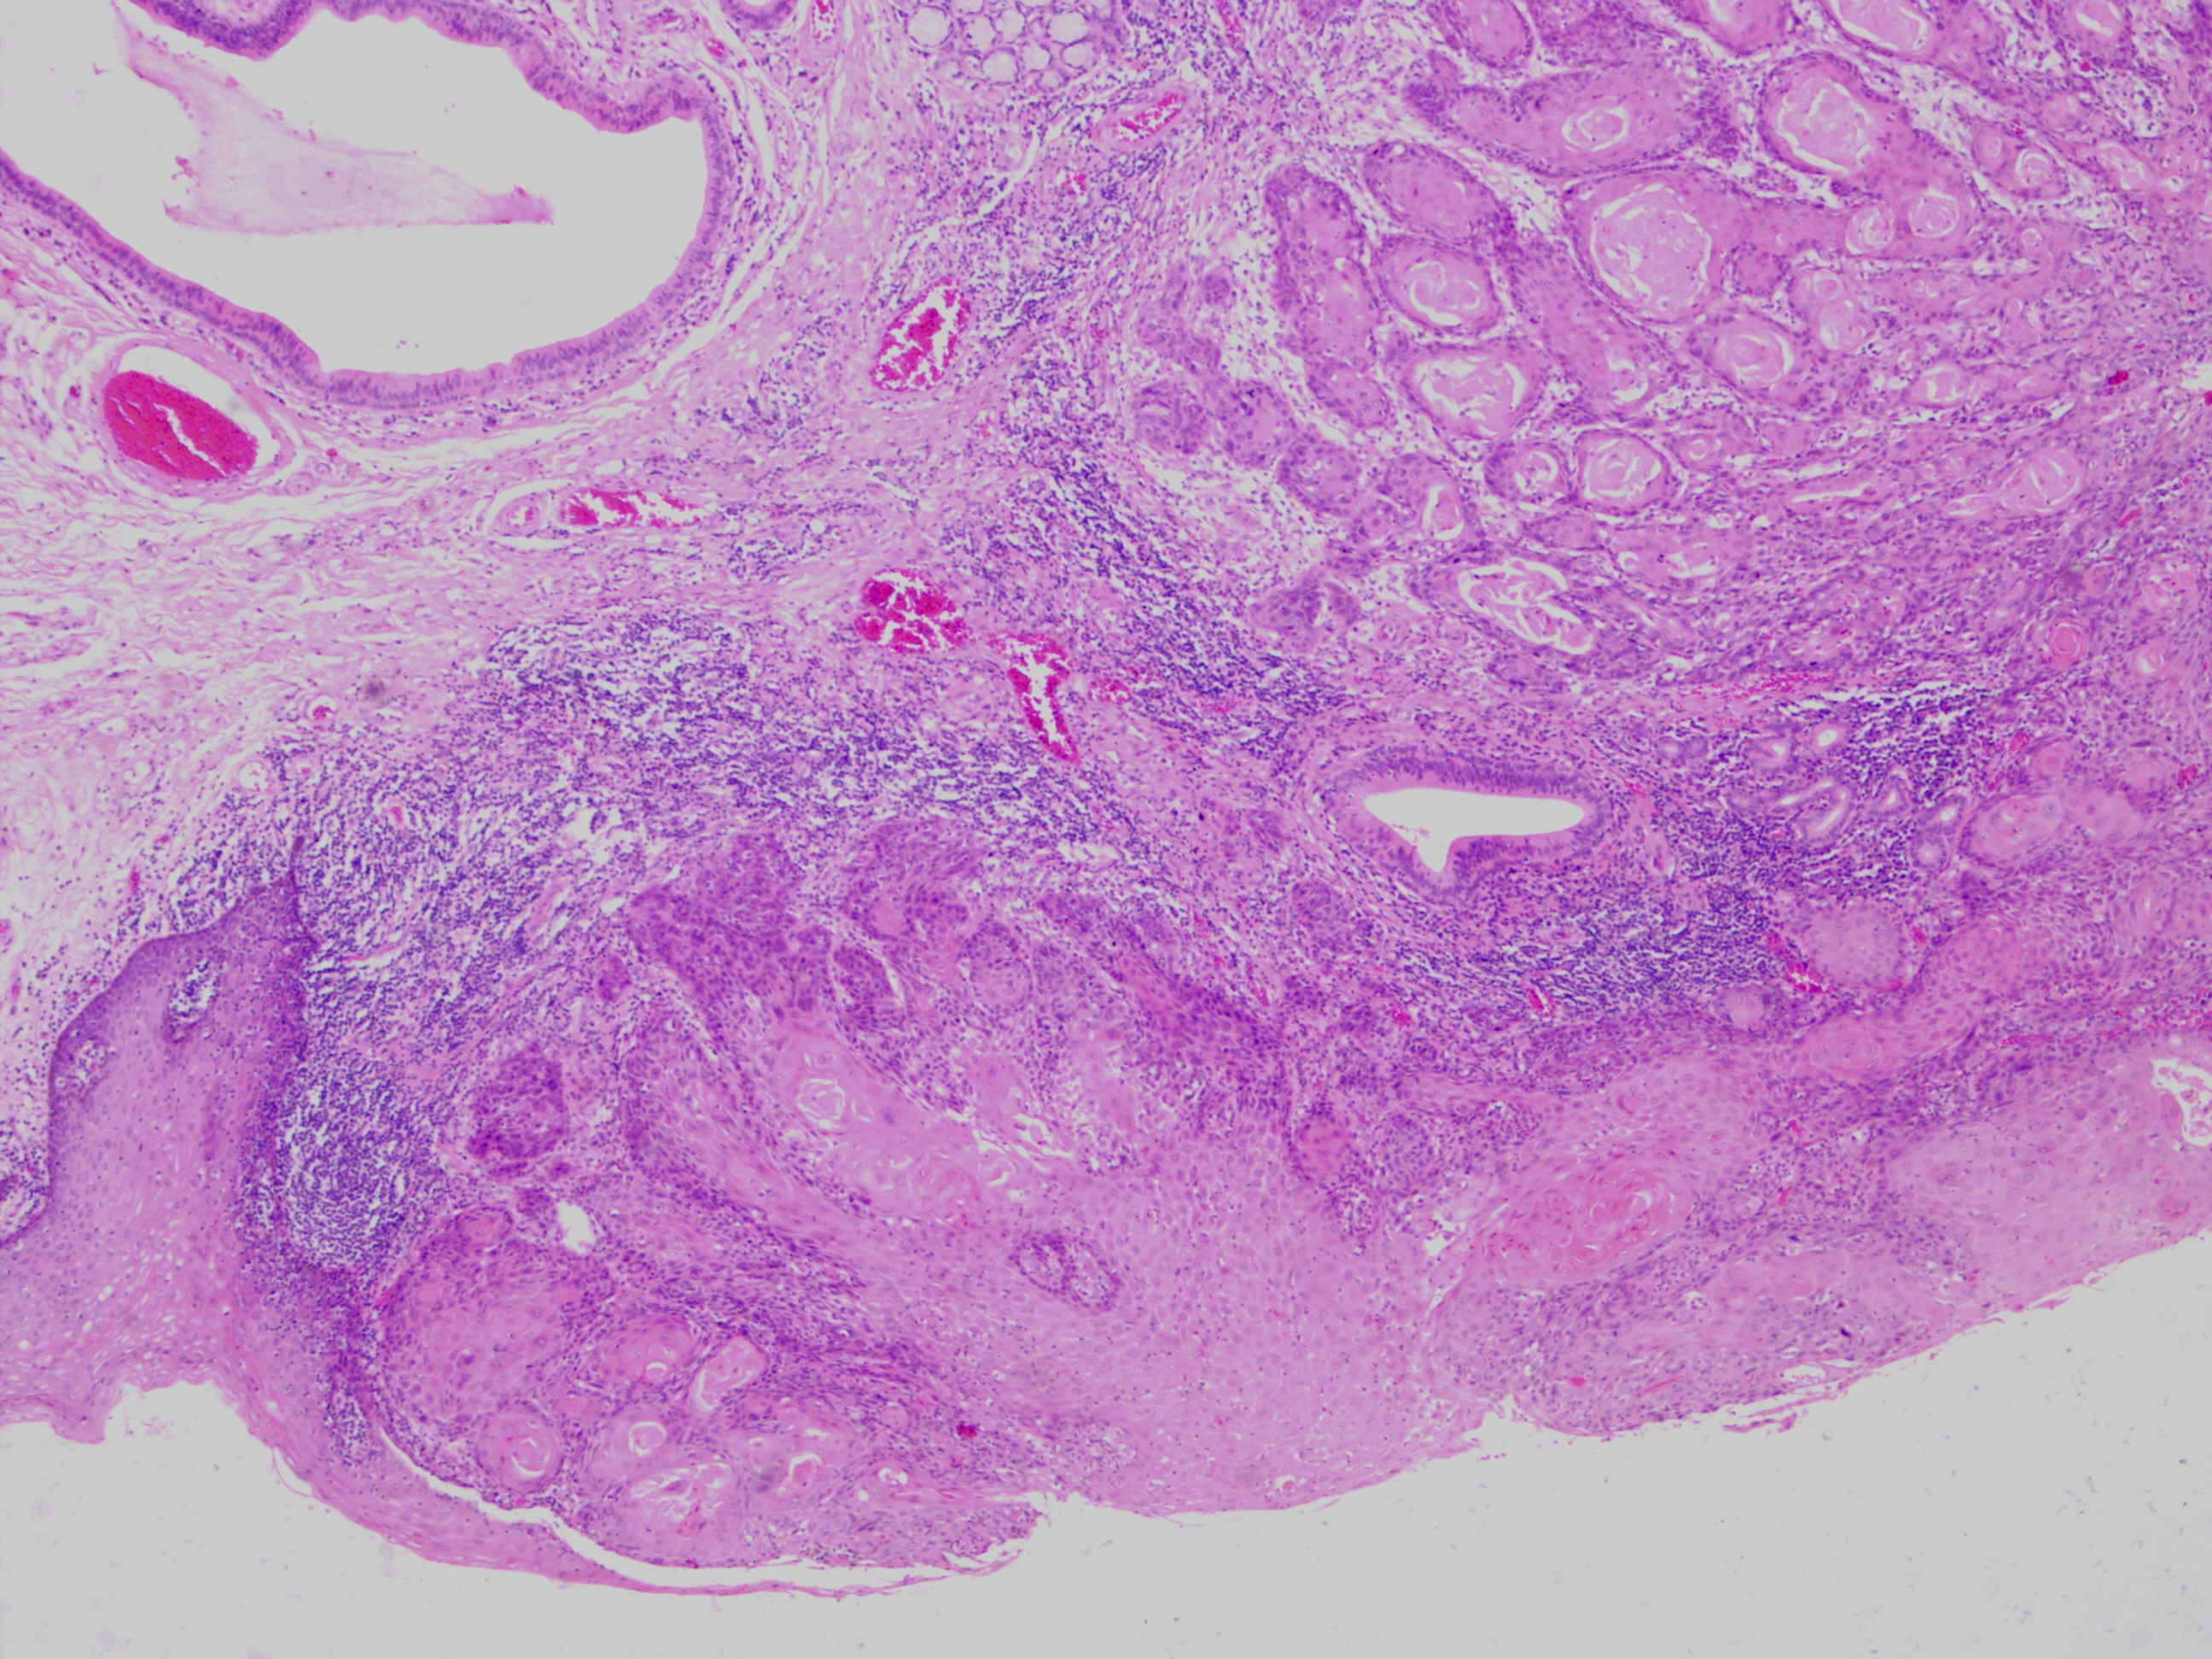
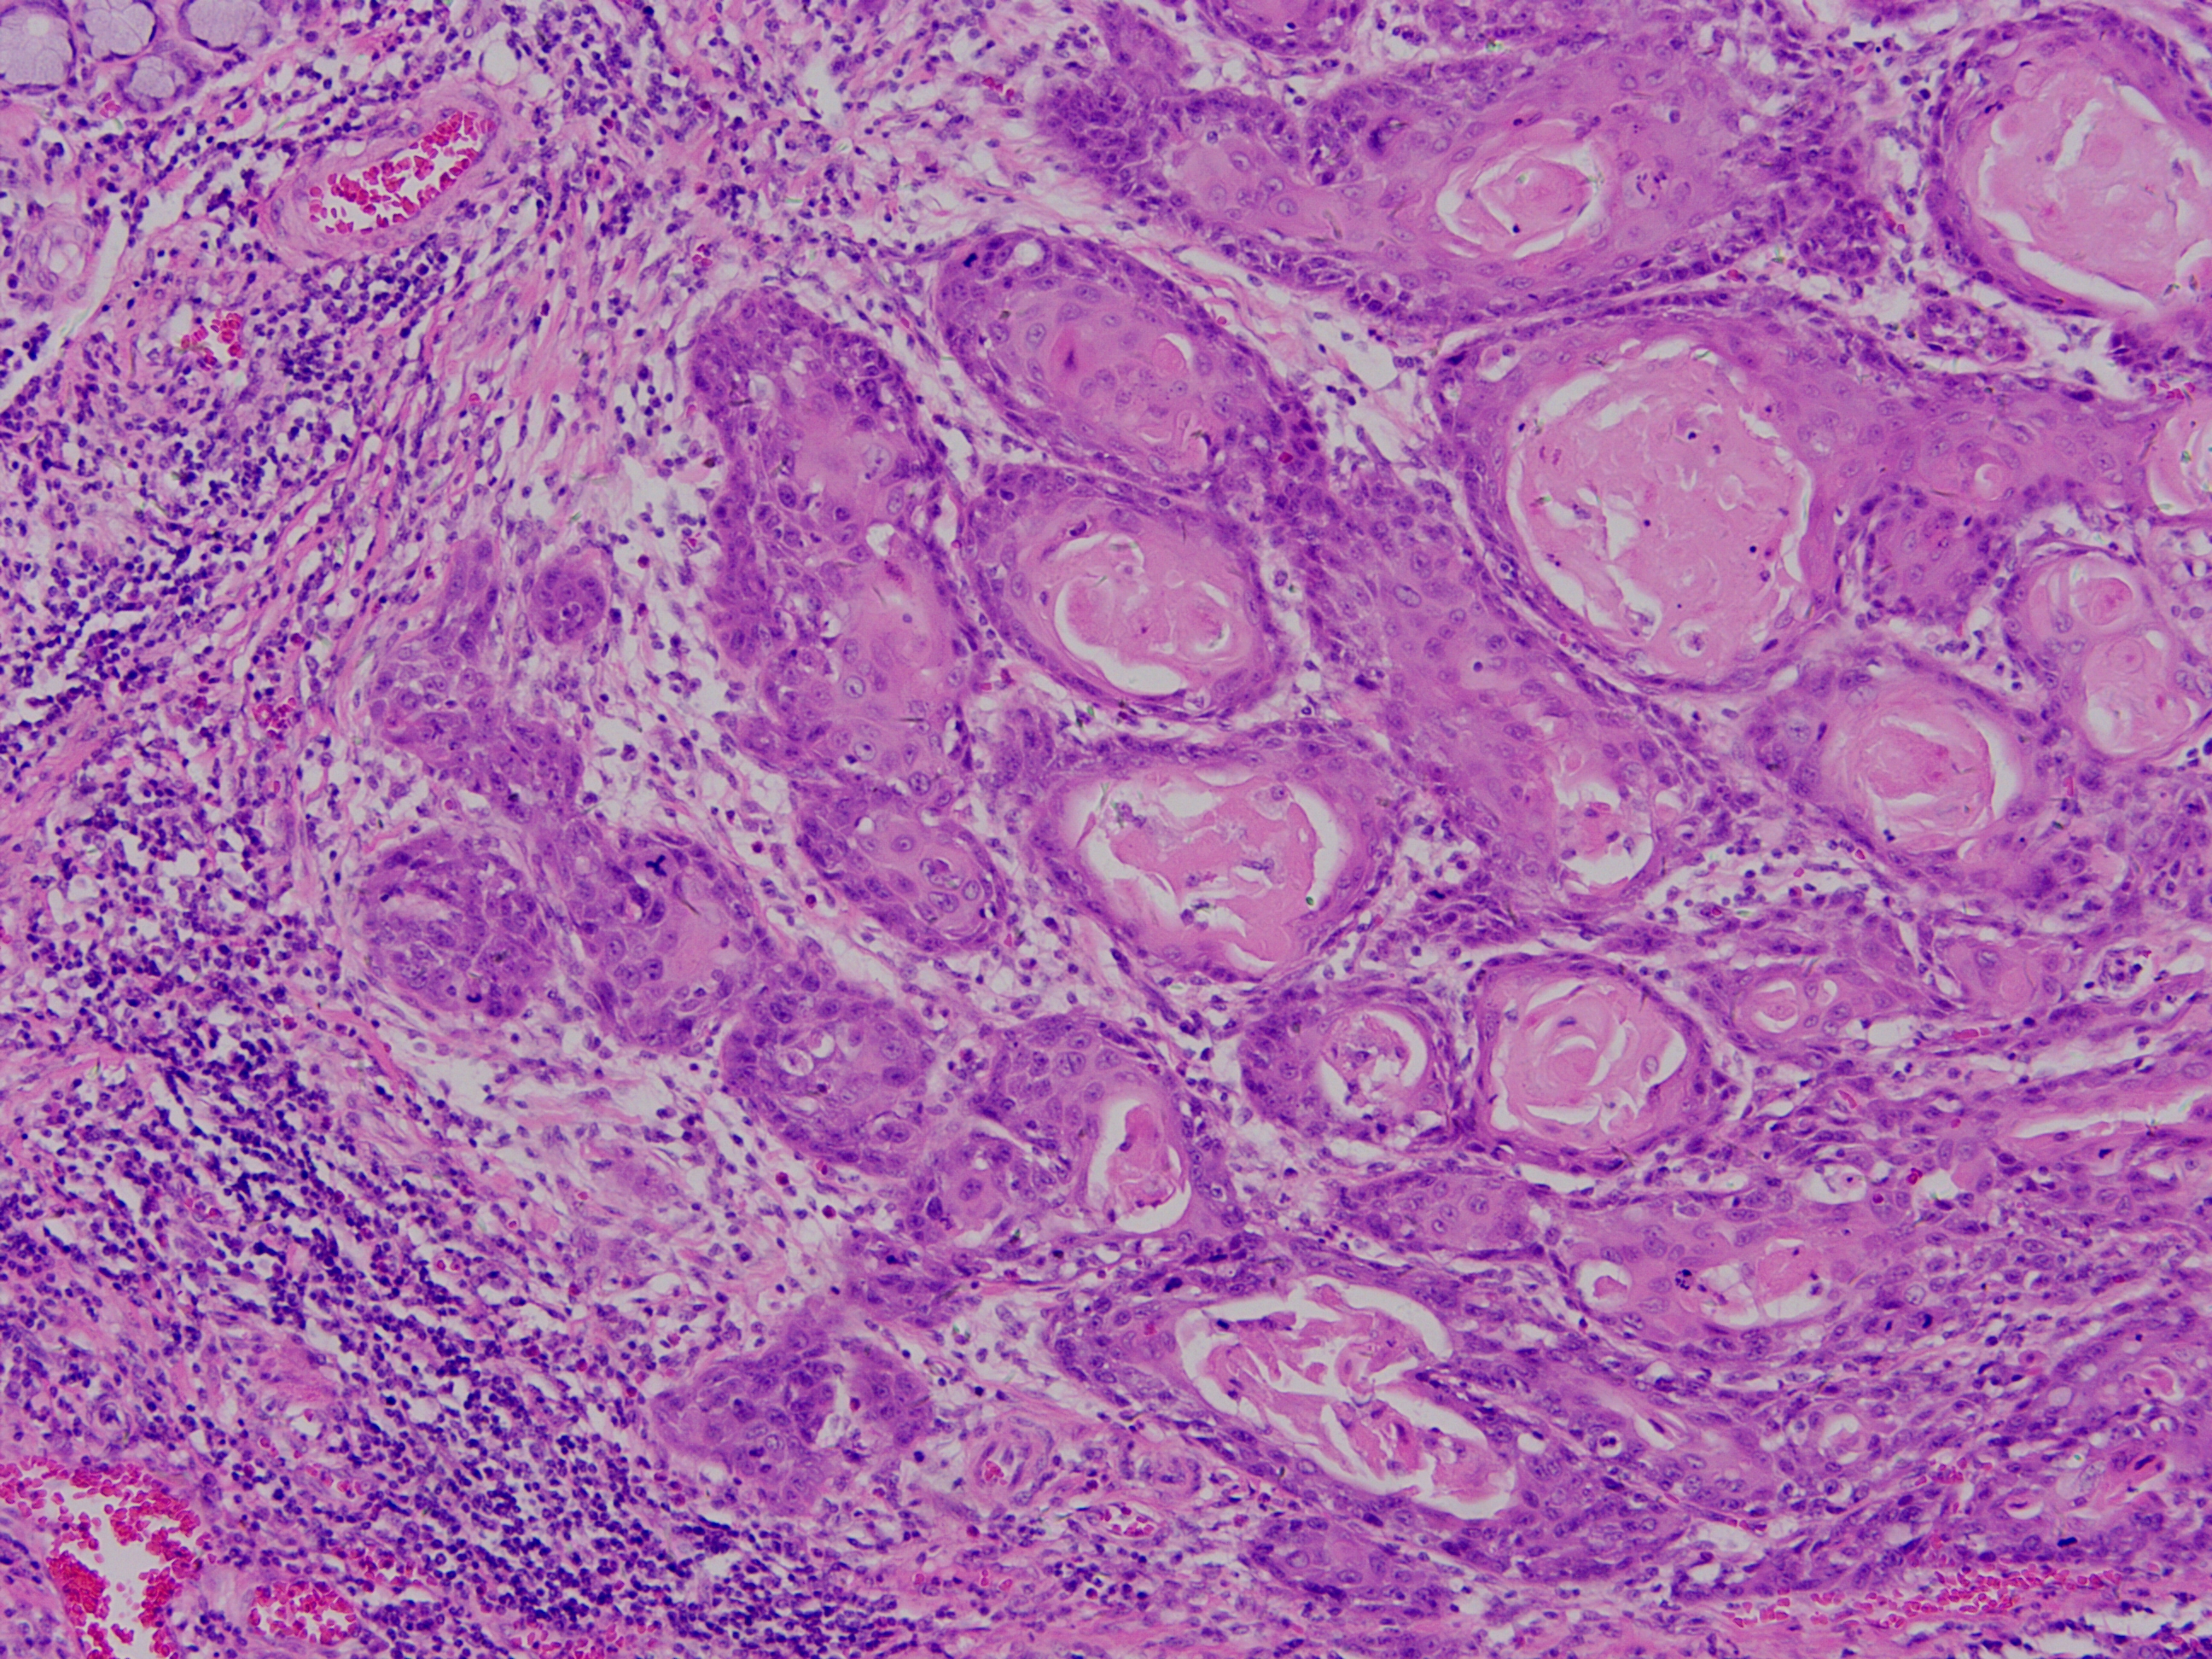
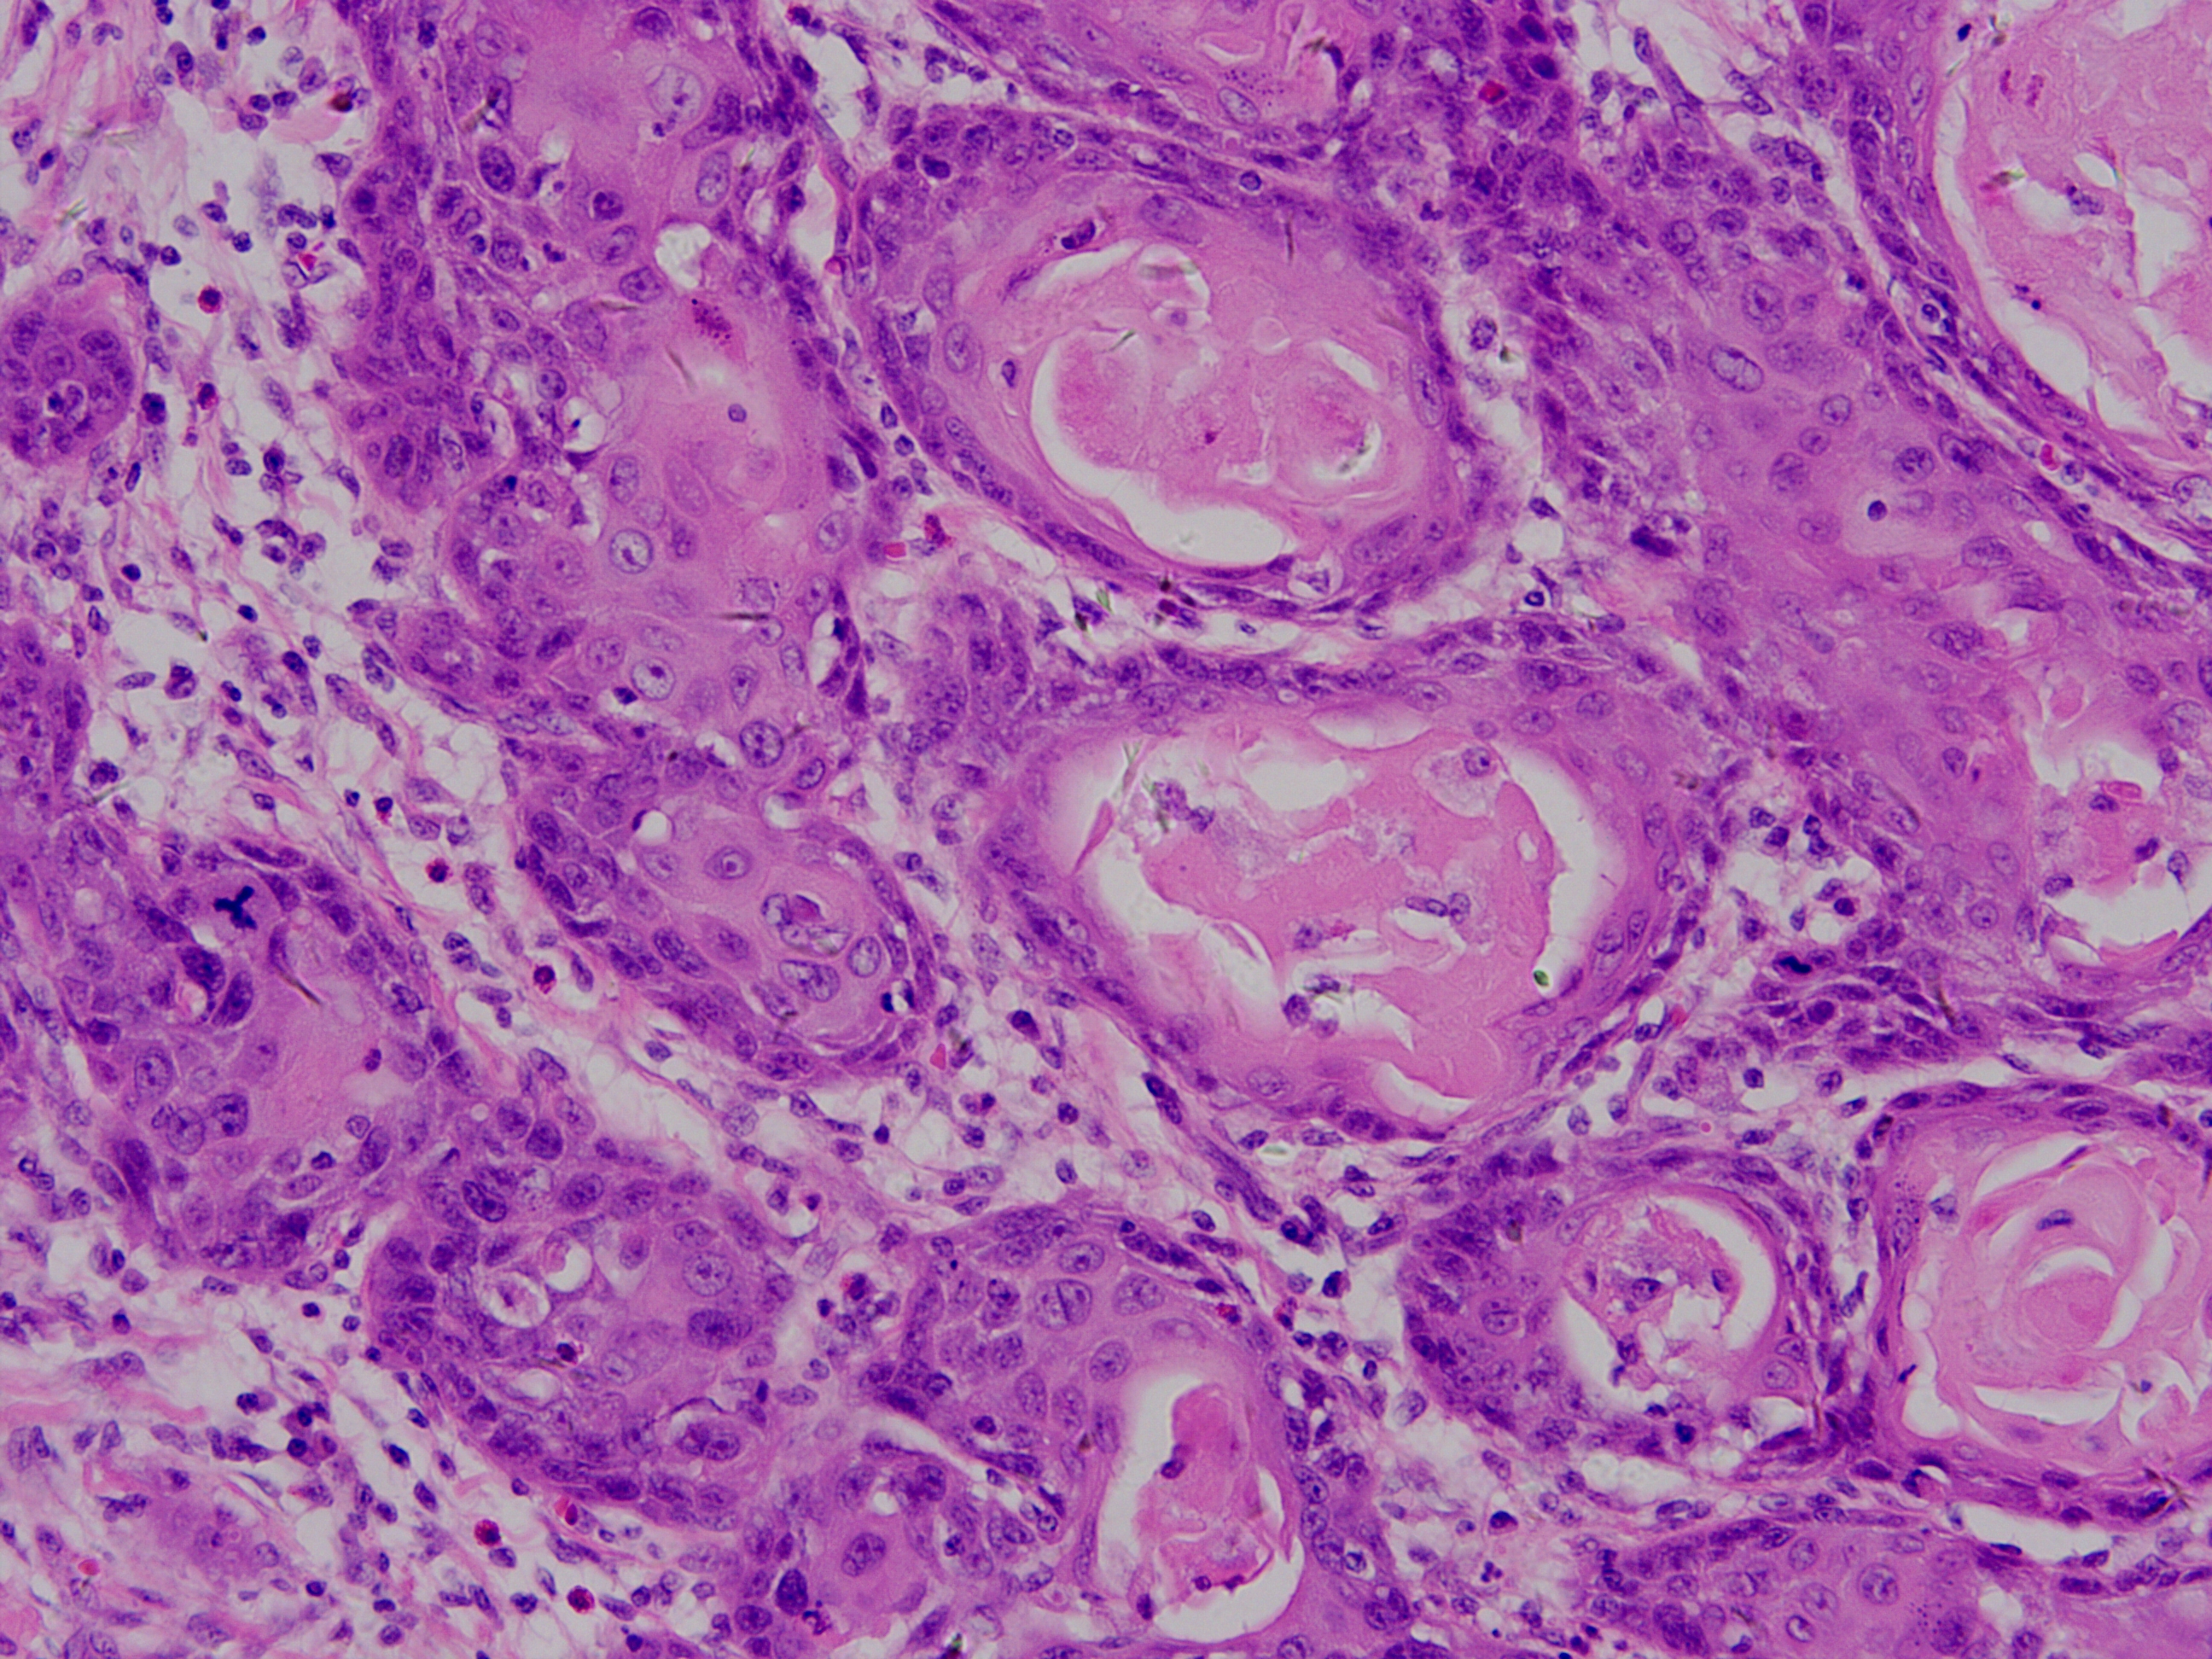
Histology of a lesion of the floor of the mouth (H&E). The pathologist photographed the tumor at original magnifications of x40, x100 and x200, in that order.
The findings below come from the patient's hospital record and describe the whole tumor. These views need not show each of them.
The tumor was diagnosed as oral squamous cell carcinoma, well differentiated. No evidence of intravascular tumor emboli, perineural invasion (PNI) or regional lymph node metastasis is recorded. The surgical margin was recorded as clear of tumor.